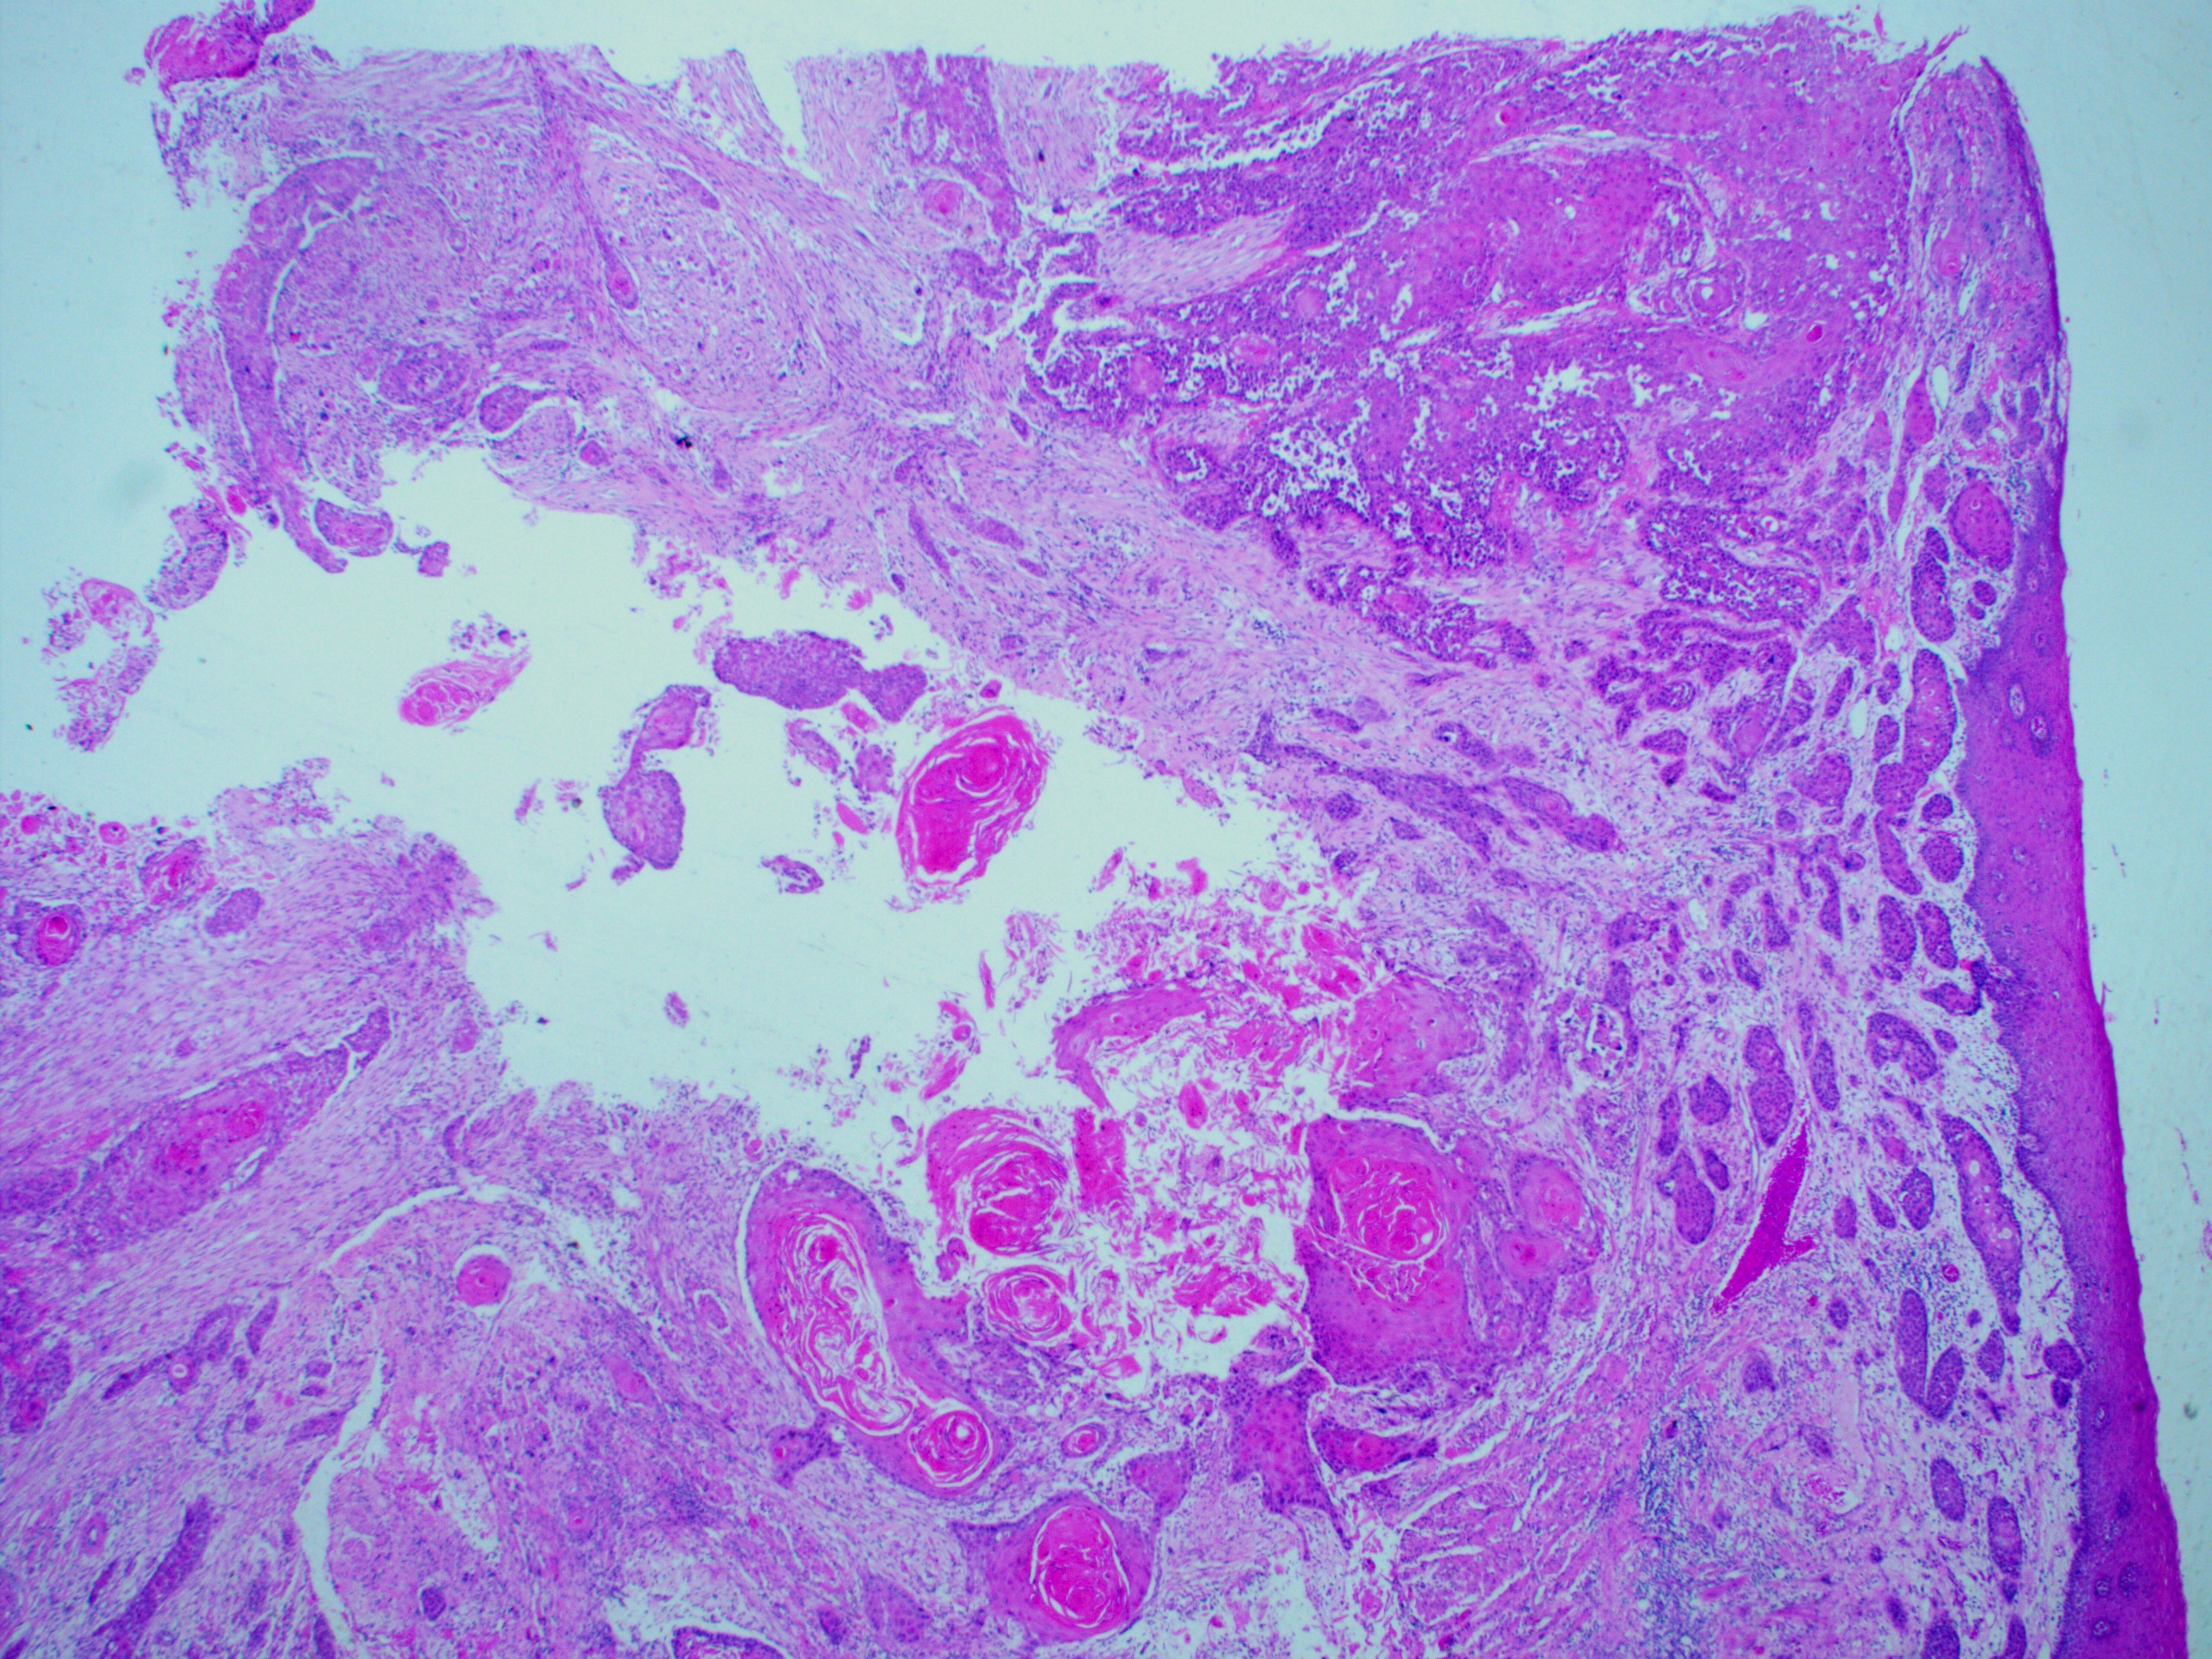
Figure 1. H&E, ×20.
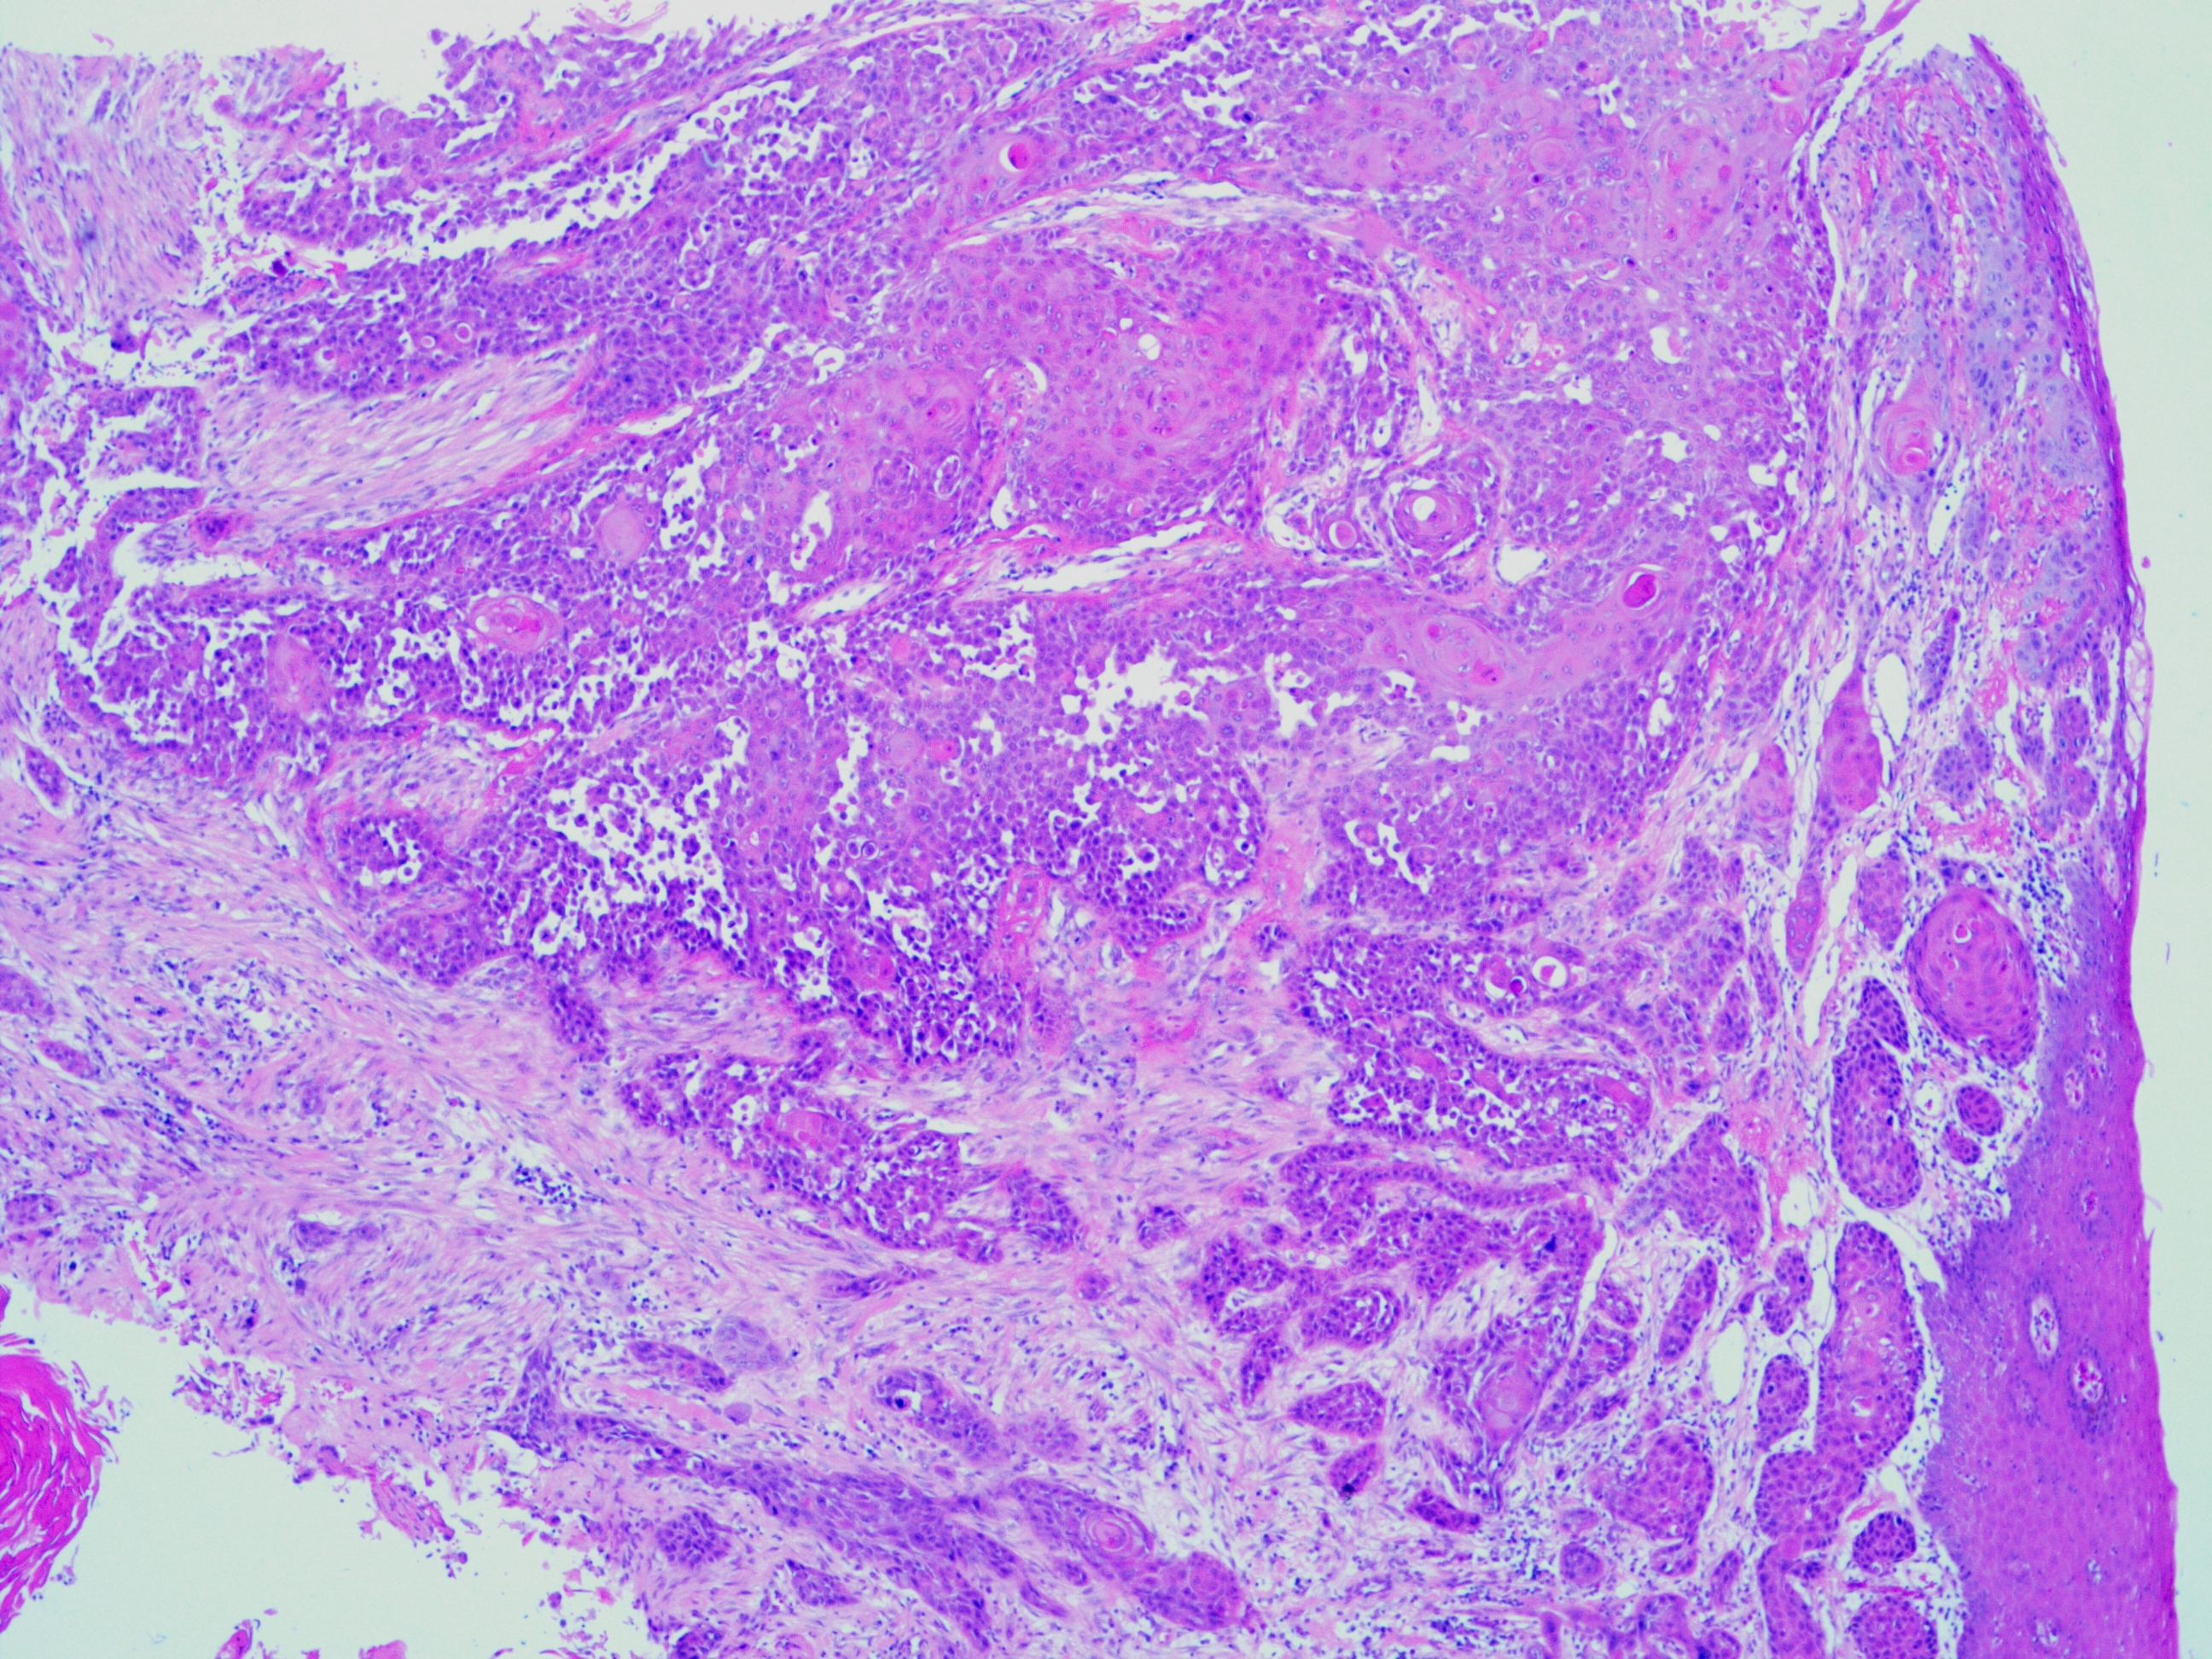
Figure 2. H&E, ×40.
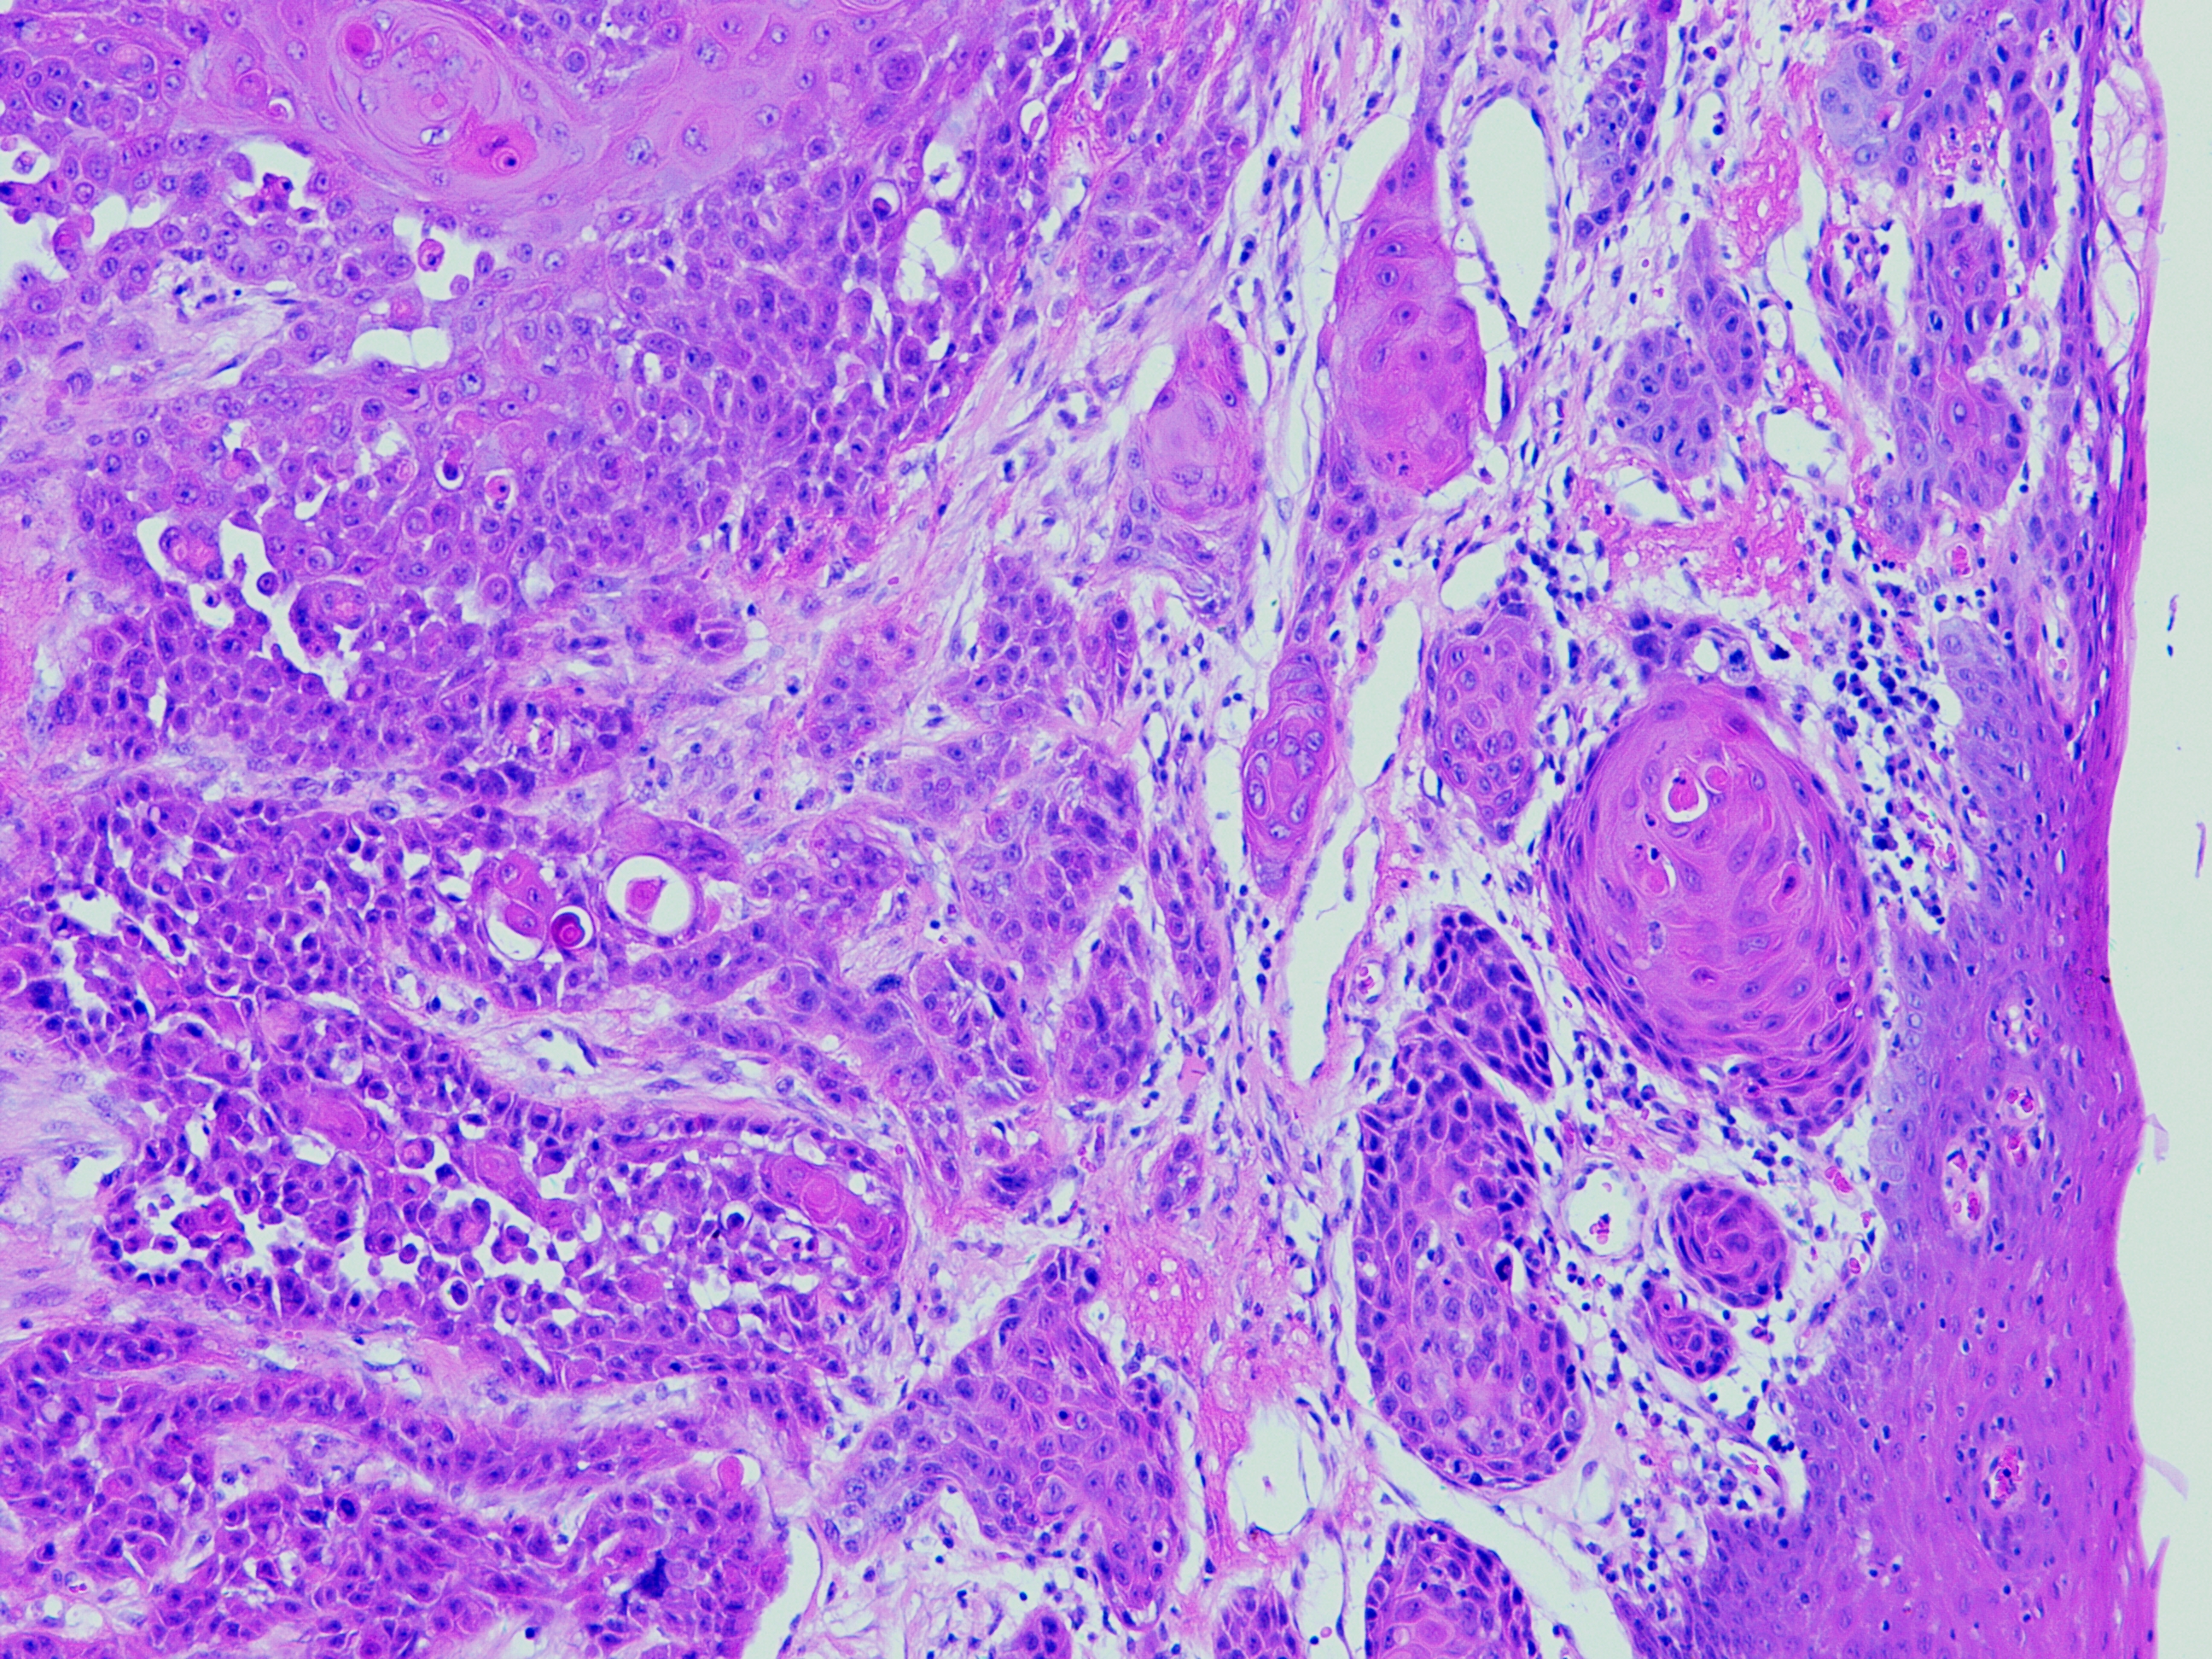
Figure 3. H&E, ×100.
Hematoxylin and eosin section from the tongue, with the lesion photographed through the microscope.
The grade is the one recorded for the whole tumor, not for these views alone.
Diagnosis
Well differentiated squamous cell carcinoma of the tongue.